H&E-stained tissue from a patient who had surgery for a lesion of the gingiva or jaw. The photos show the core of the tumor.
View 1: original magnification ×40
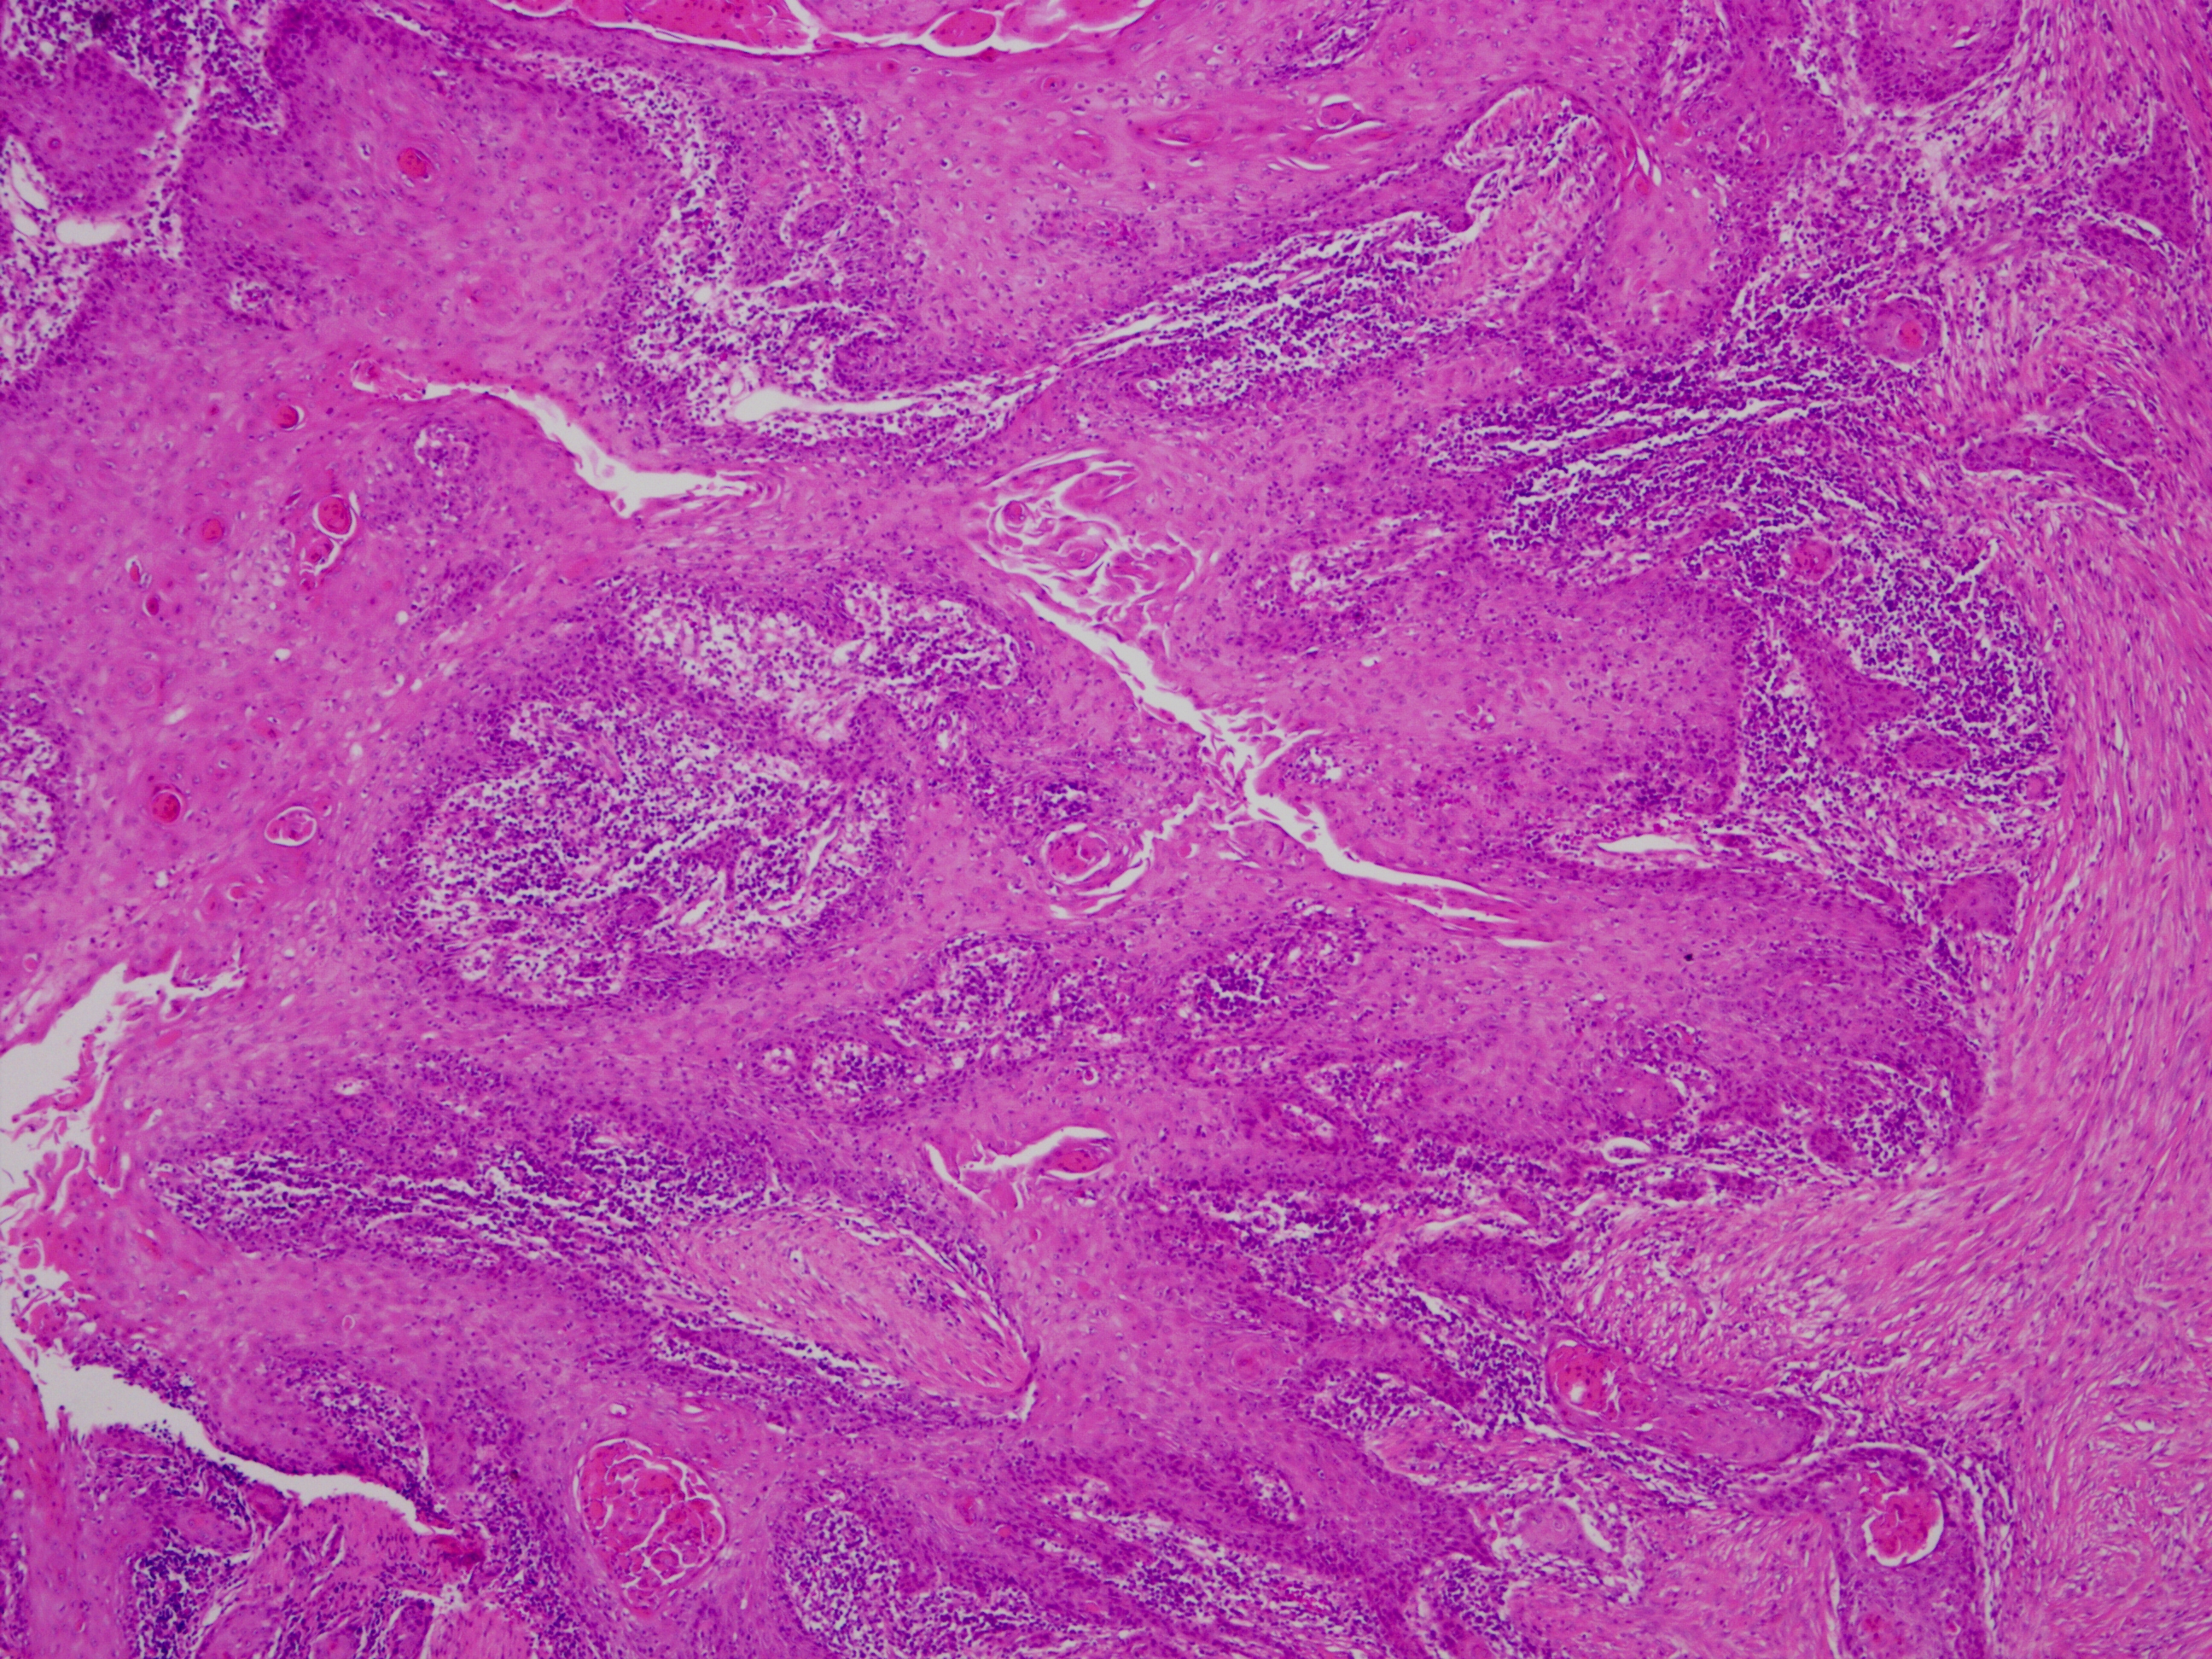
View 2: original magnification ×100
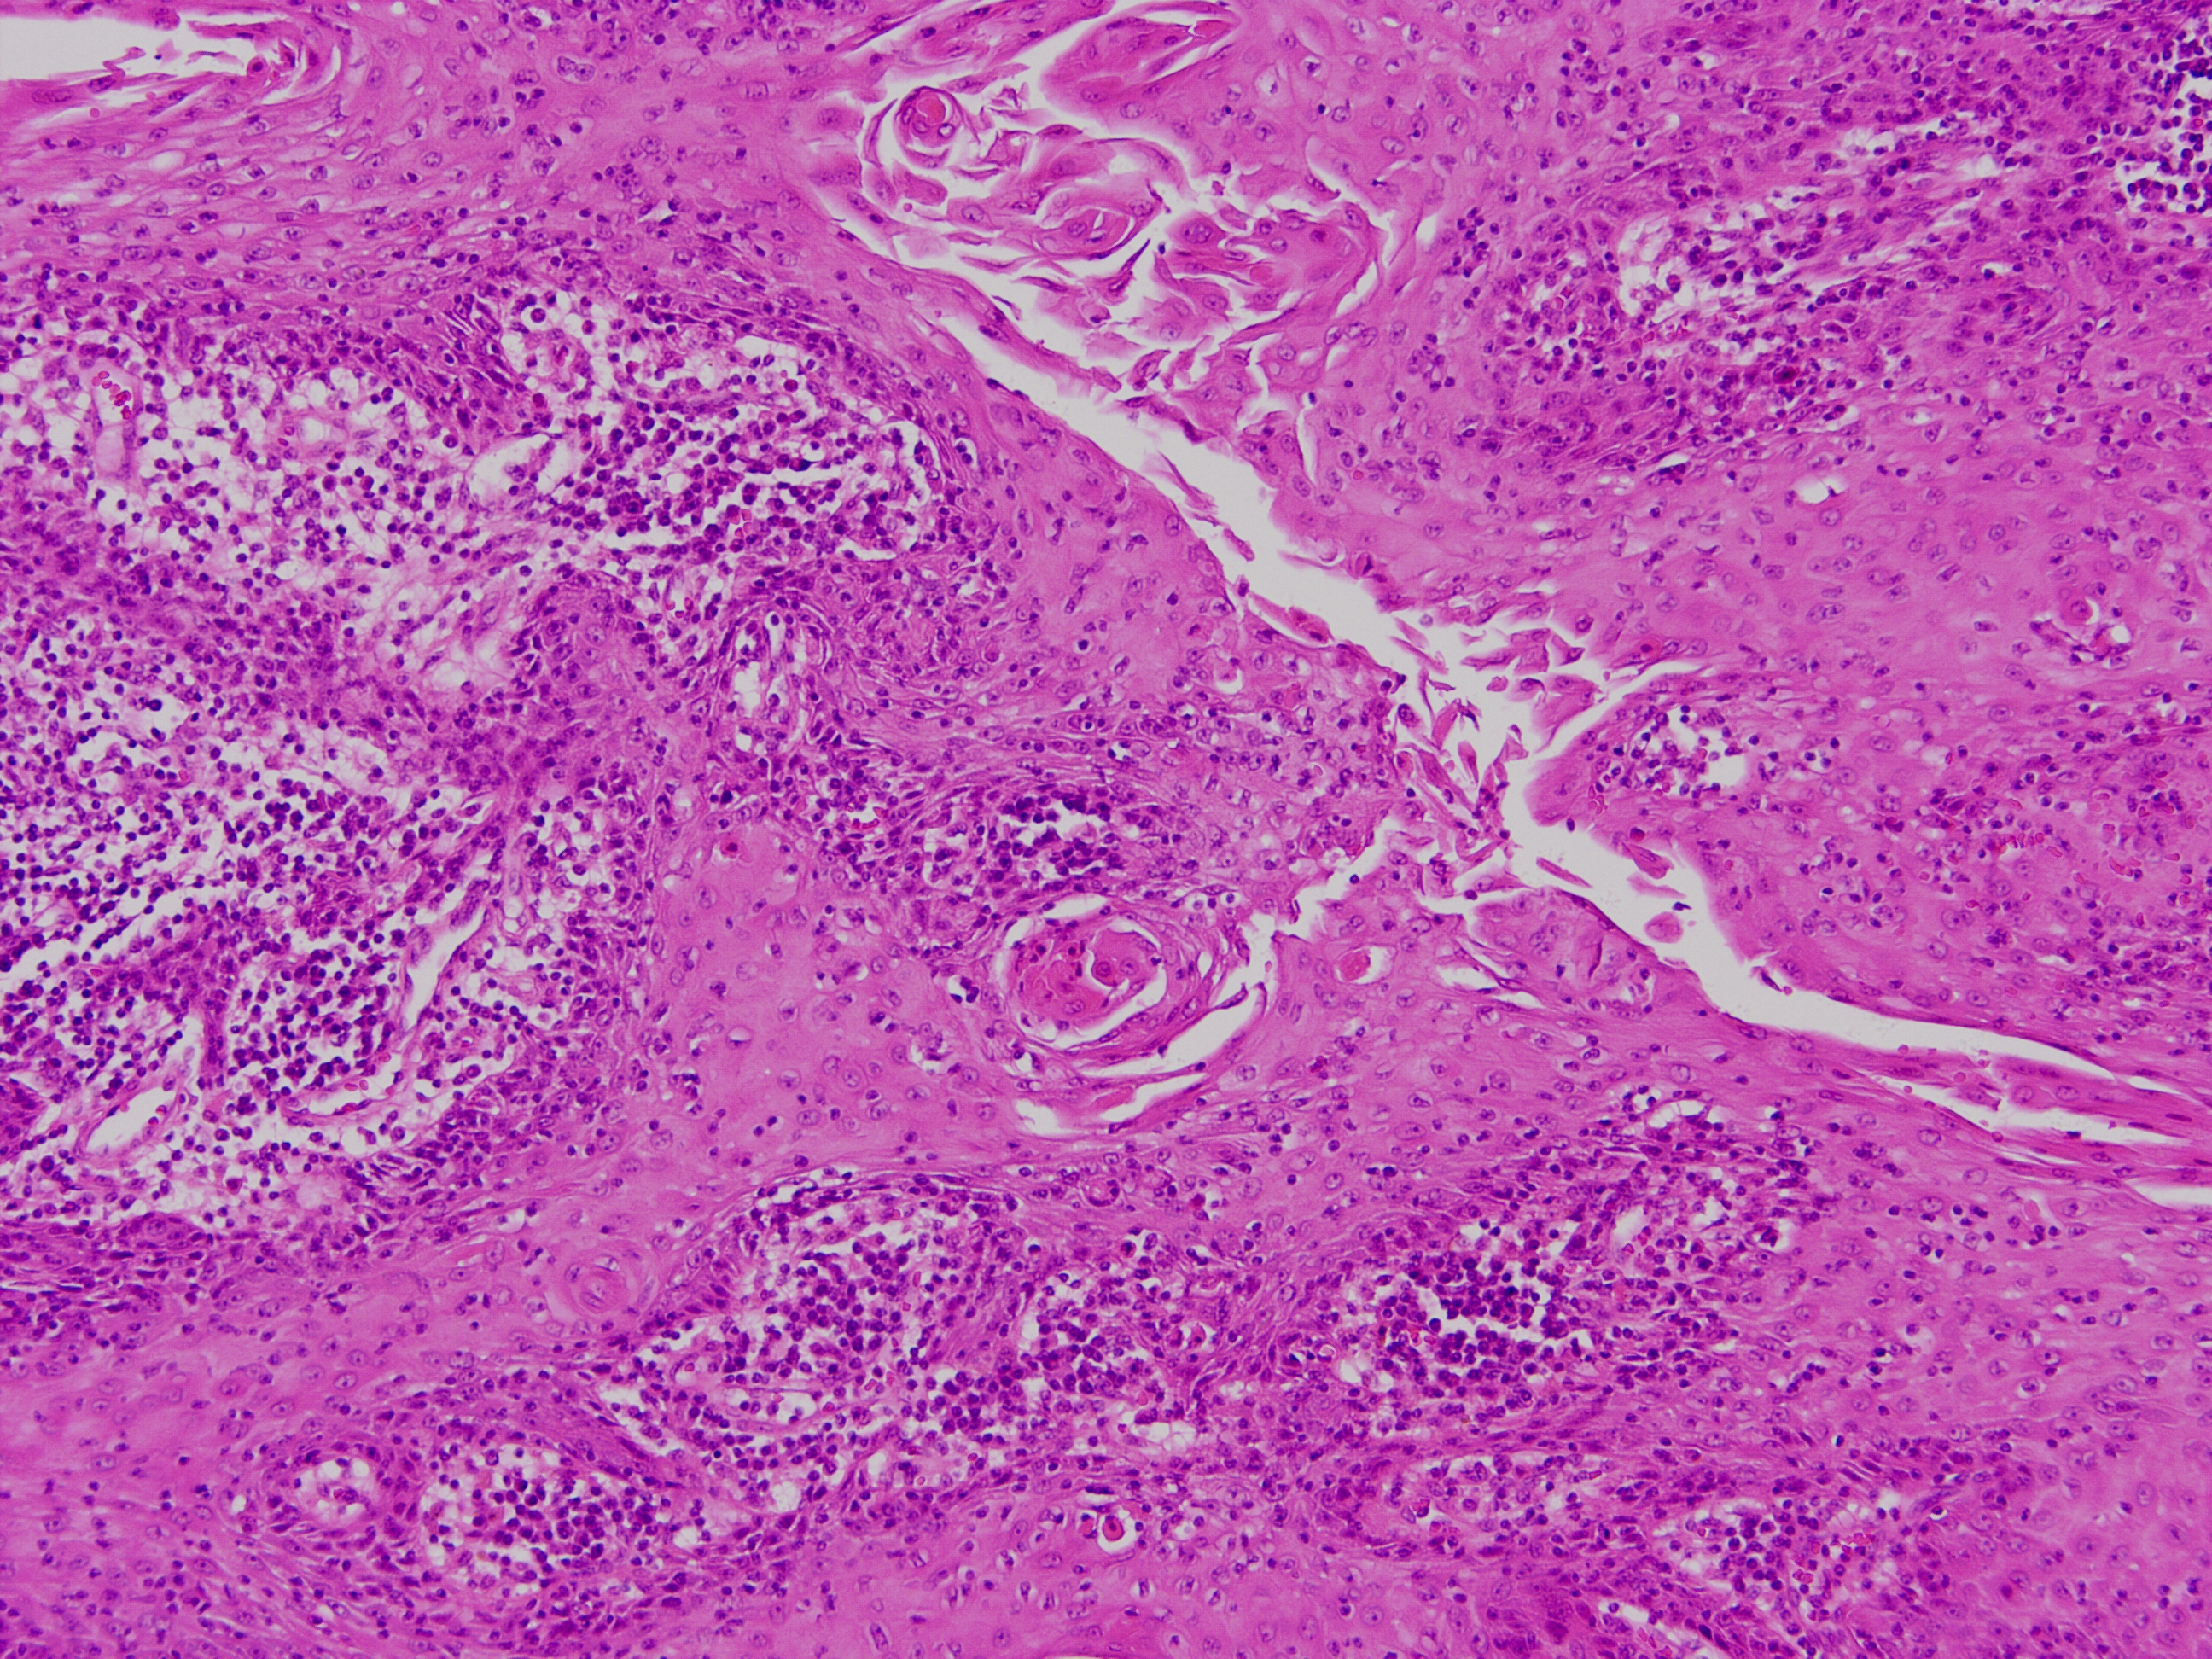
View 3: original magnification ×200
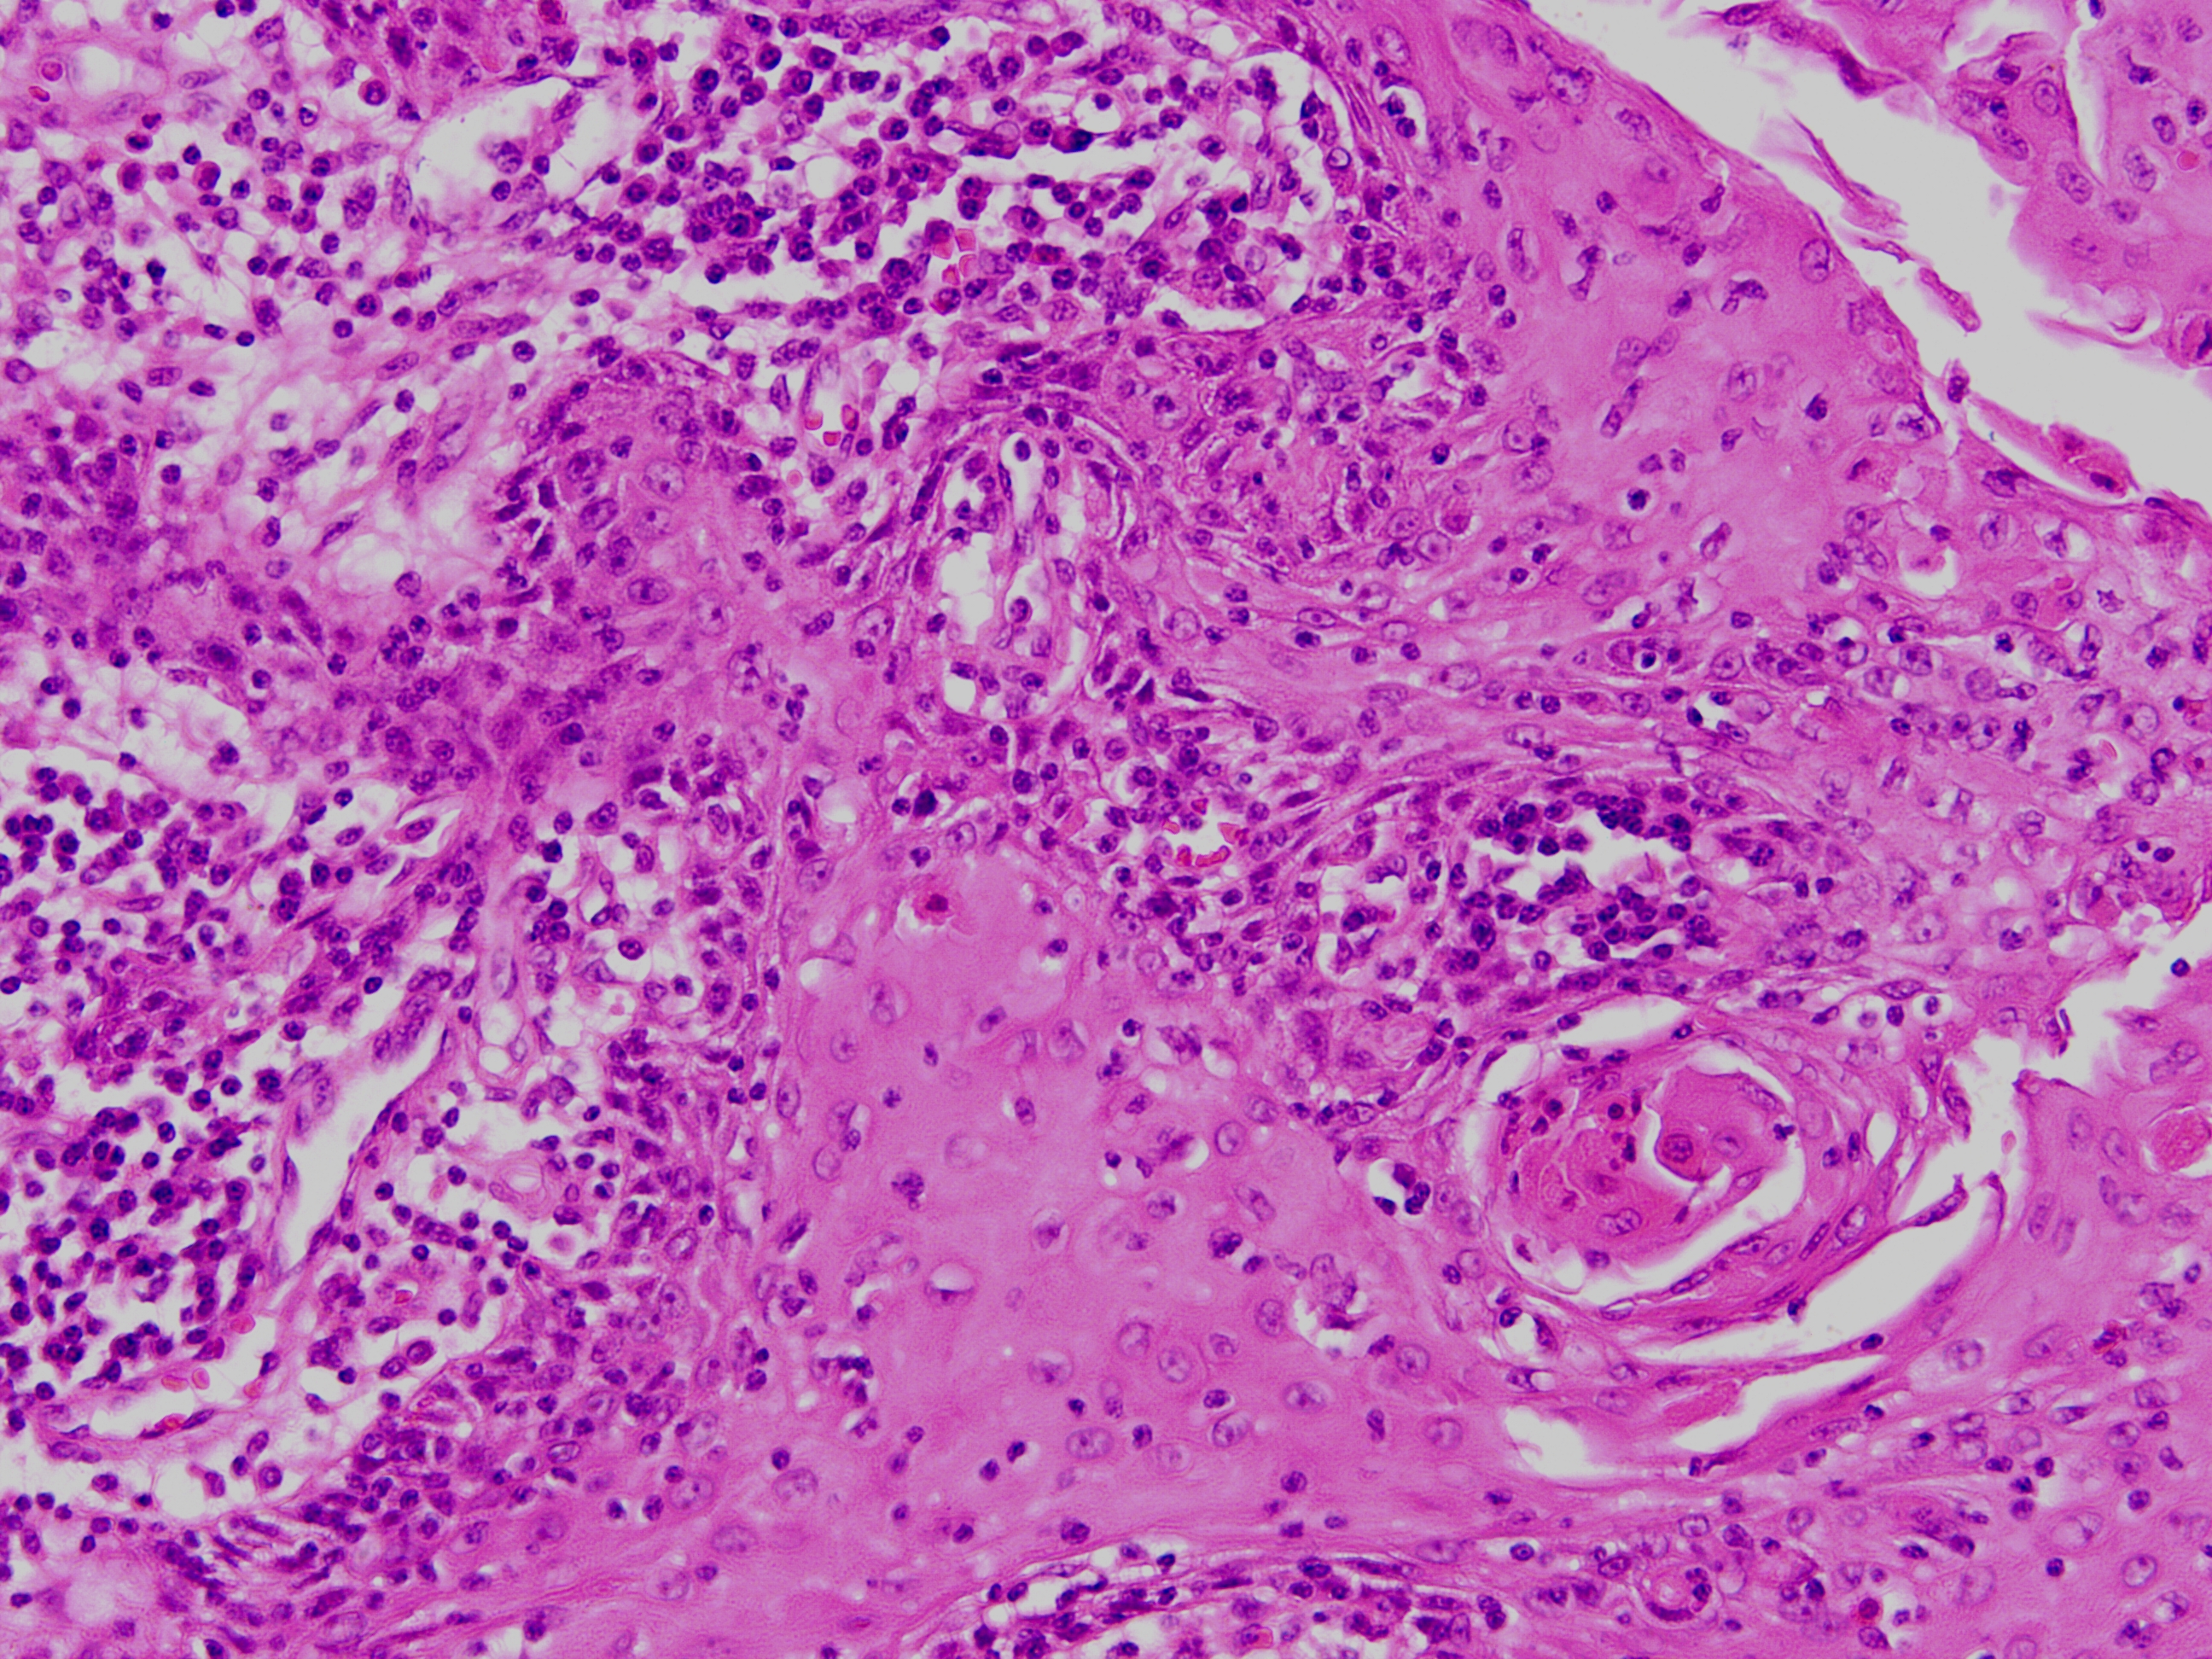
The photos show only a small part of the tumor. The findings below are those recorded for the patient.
{"diagnosis": "oral squamous cell carcinoma", "differentiation": "moderately differentiated", "recorded_in_chart": {"perineural_invasion": false, "vascular_invasion": false, "lymph_node_metastasis": true, "resection_margin": "negative"}}